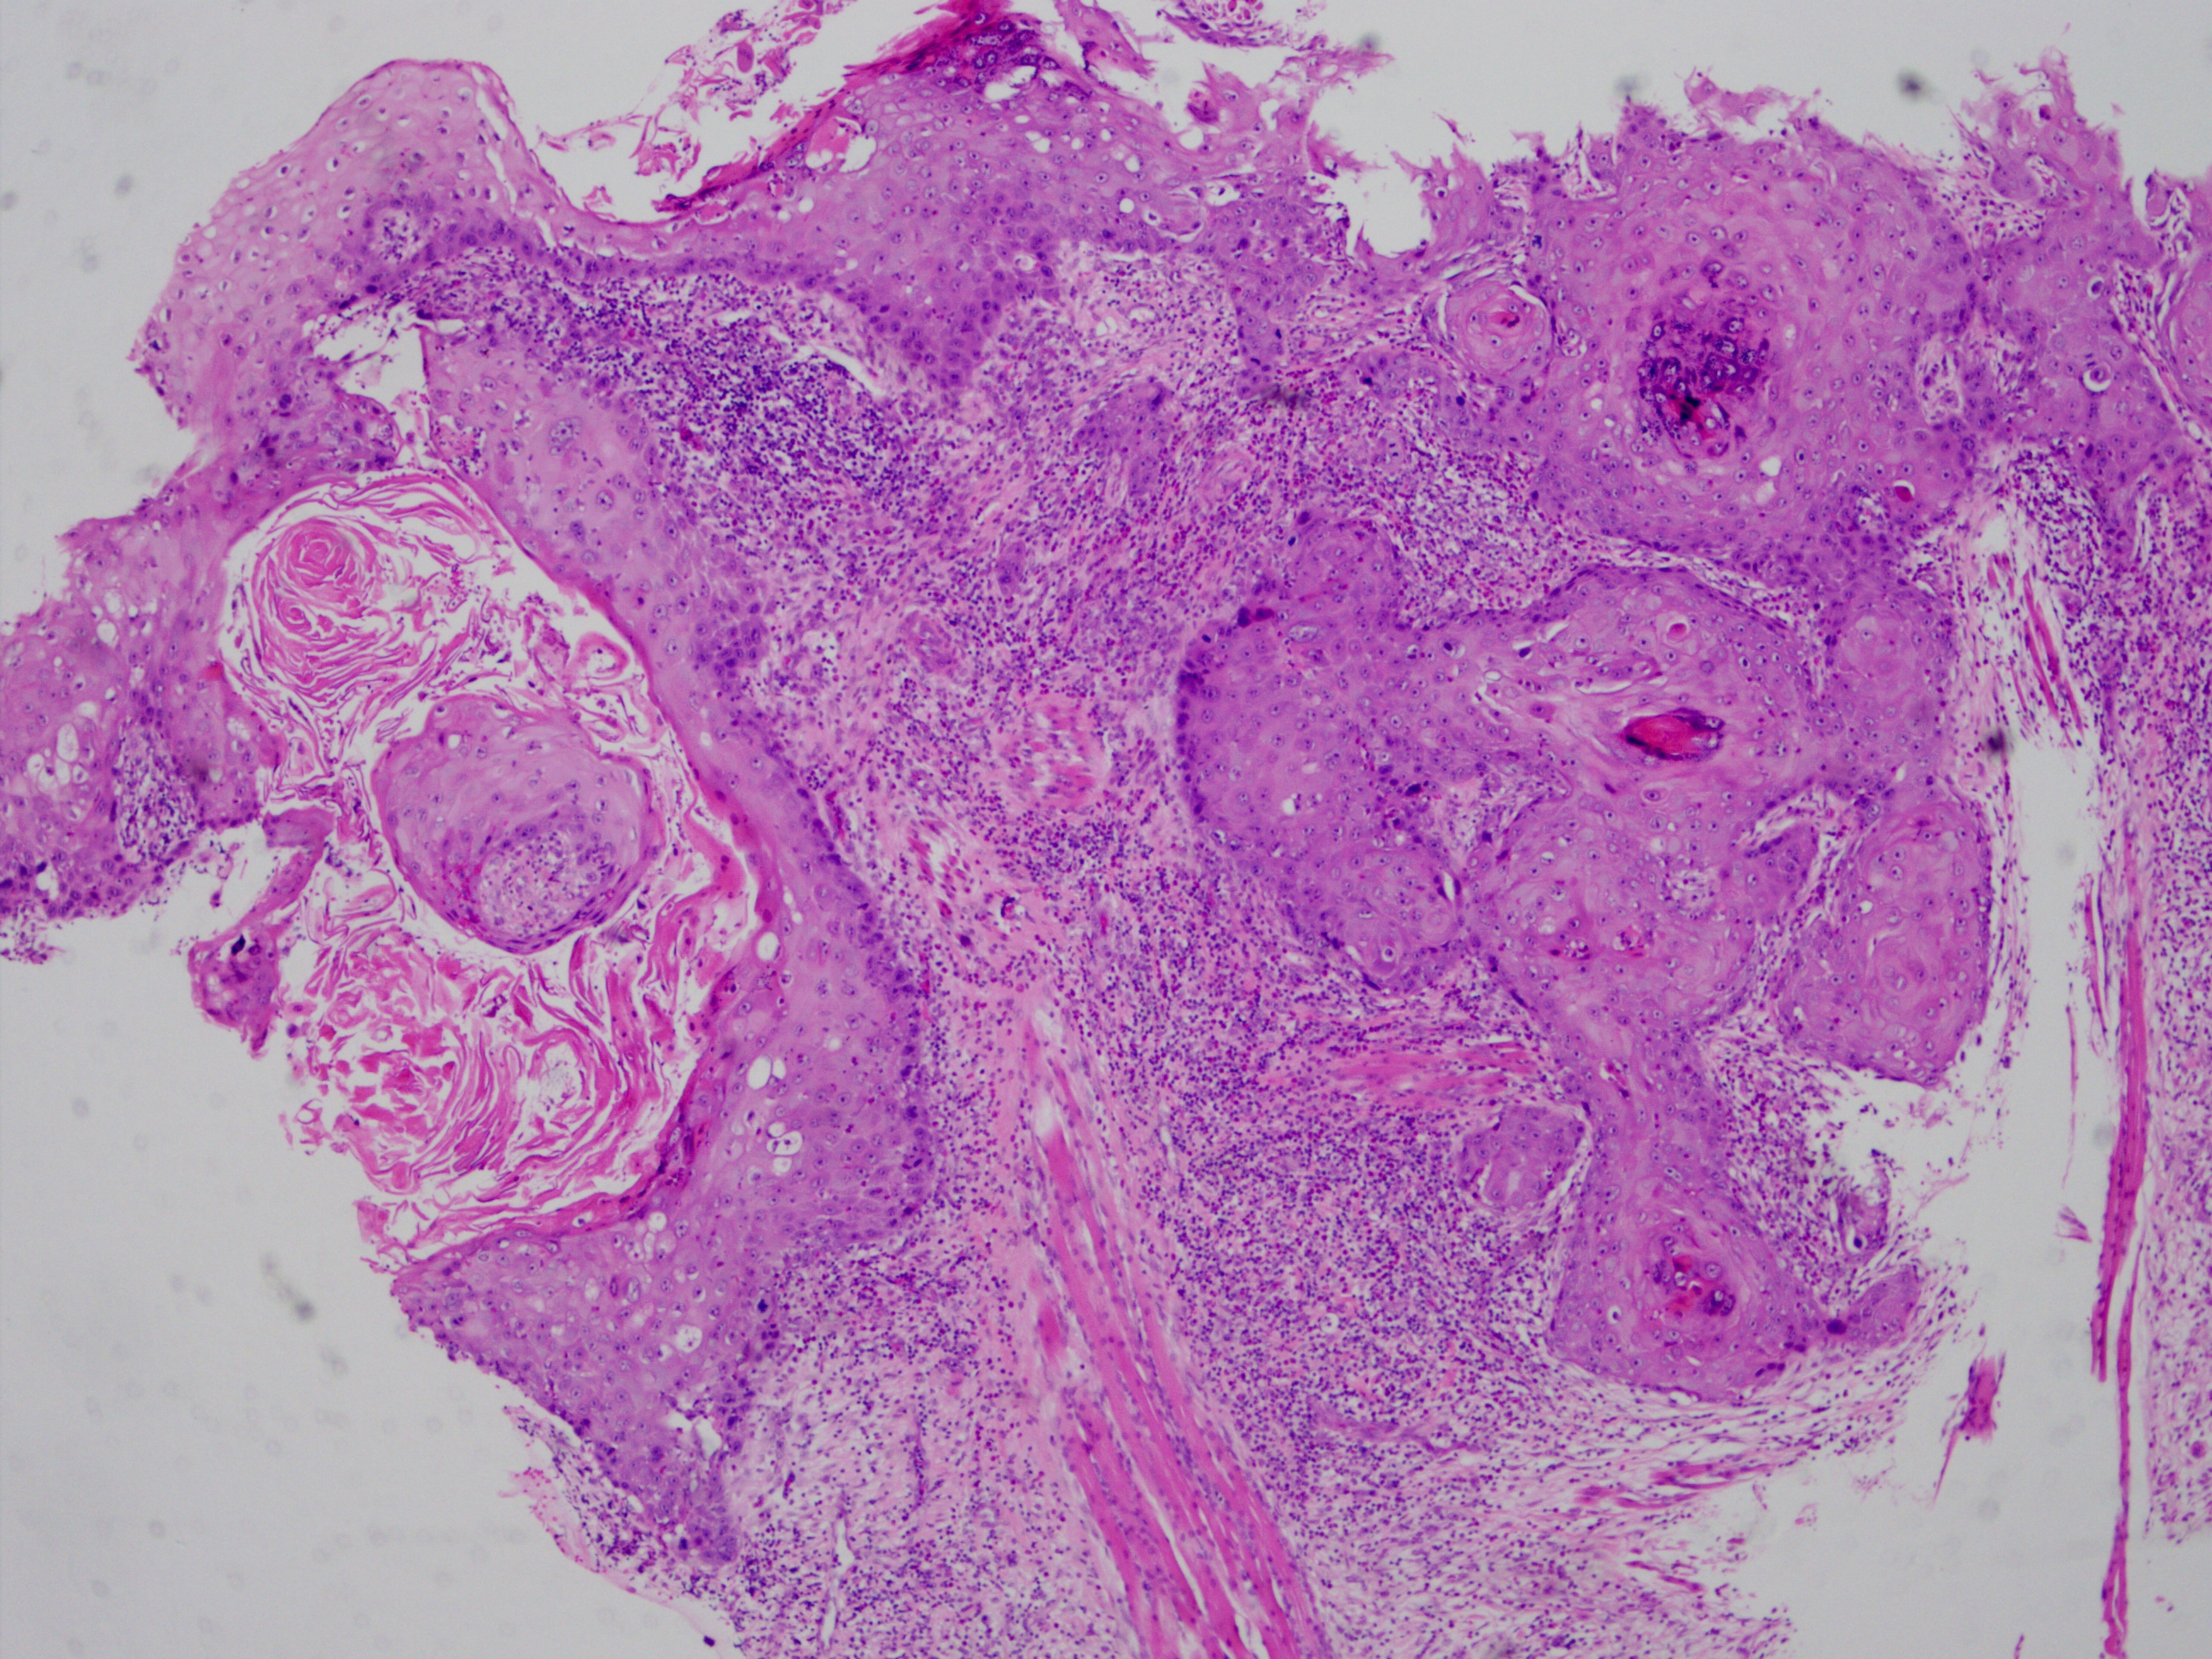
Figure 1. H&E, 4× objective.
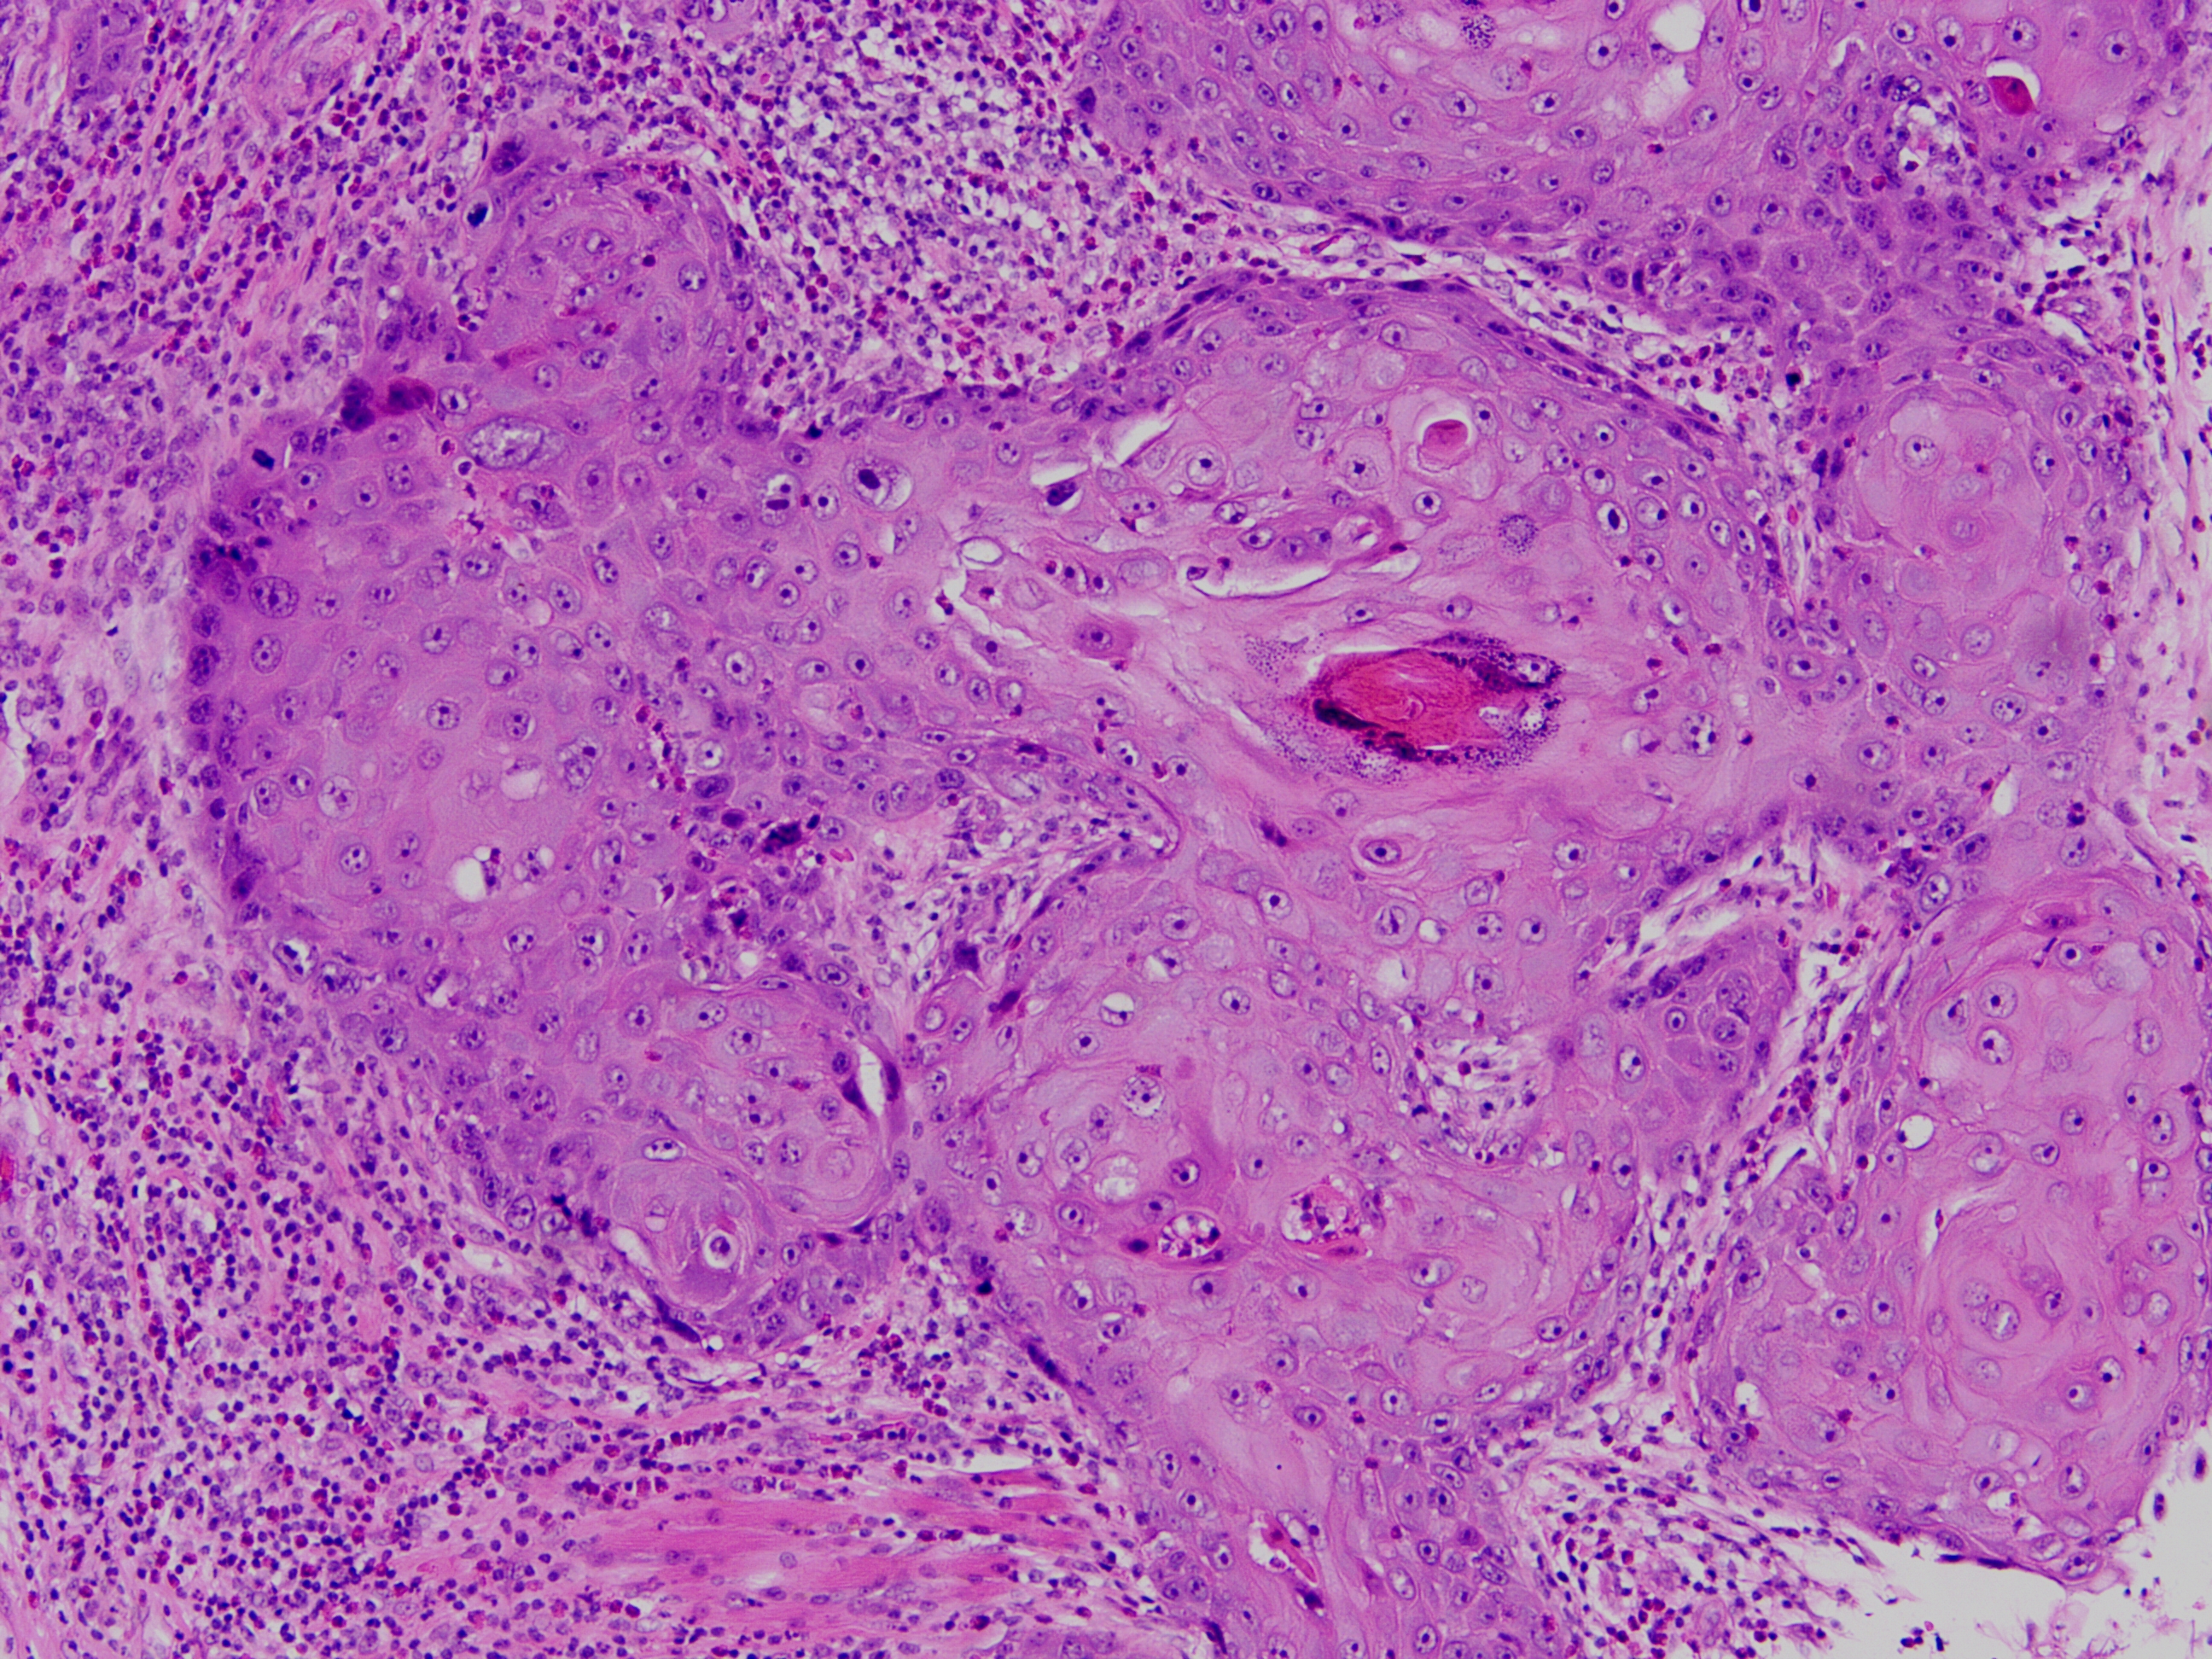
Figure 2. H&E, 10× objective.
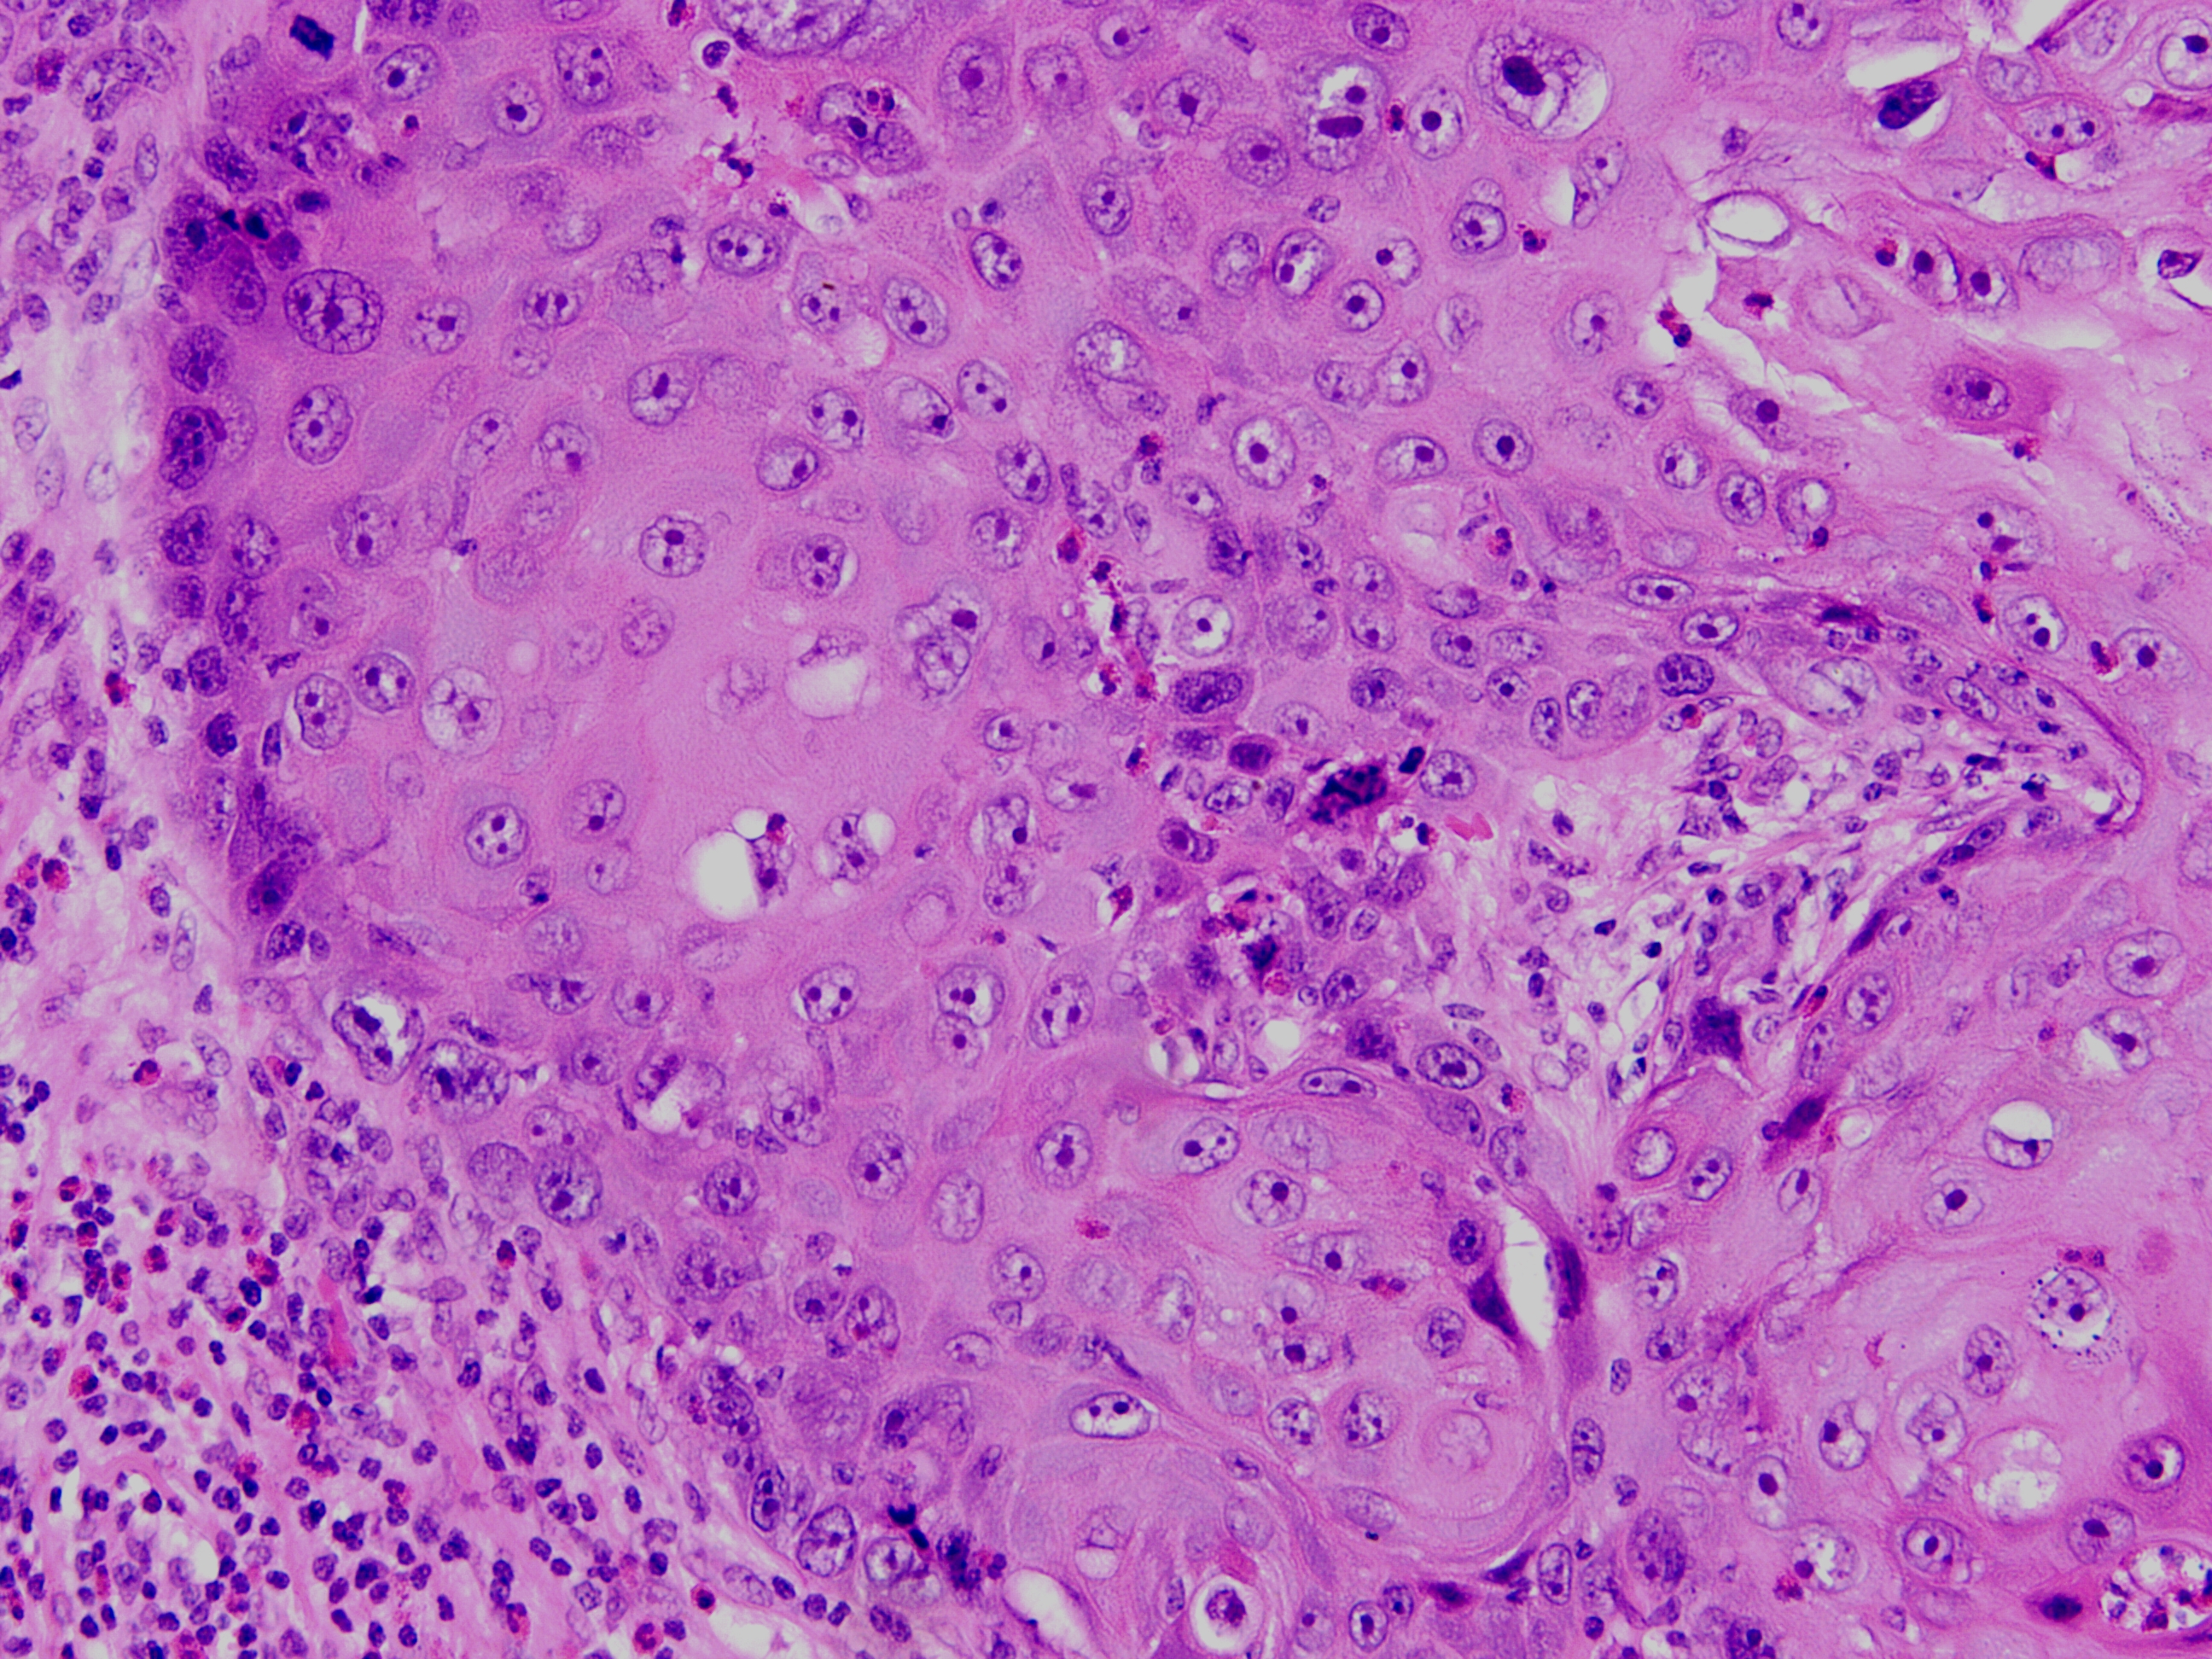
Figure 3. H&E, 20× objective.
Paraffin section from the tongue, H&E: three microscope photos from the tumor.
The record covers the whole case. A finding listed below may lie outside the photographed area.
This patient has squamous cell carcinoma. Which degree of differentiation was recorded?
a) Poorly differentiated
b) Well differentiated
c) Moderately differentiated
Answer: a) Poorly differentiated.
The record shows no vascular invasion, perineural invasion (PNI) or regional lymph node metastasis. The record gives the surgical margin as clear of tumor.